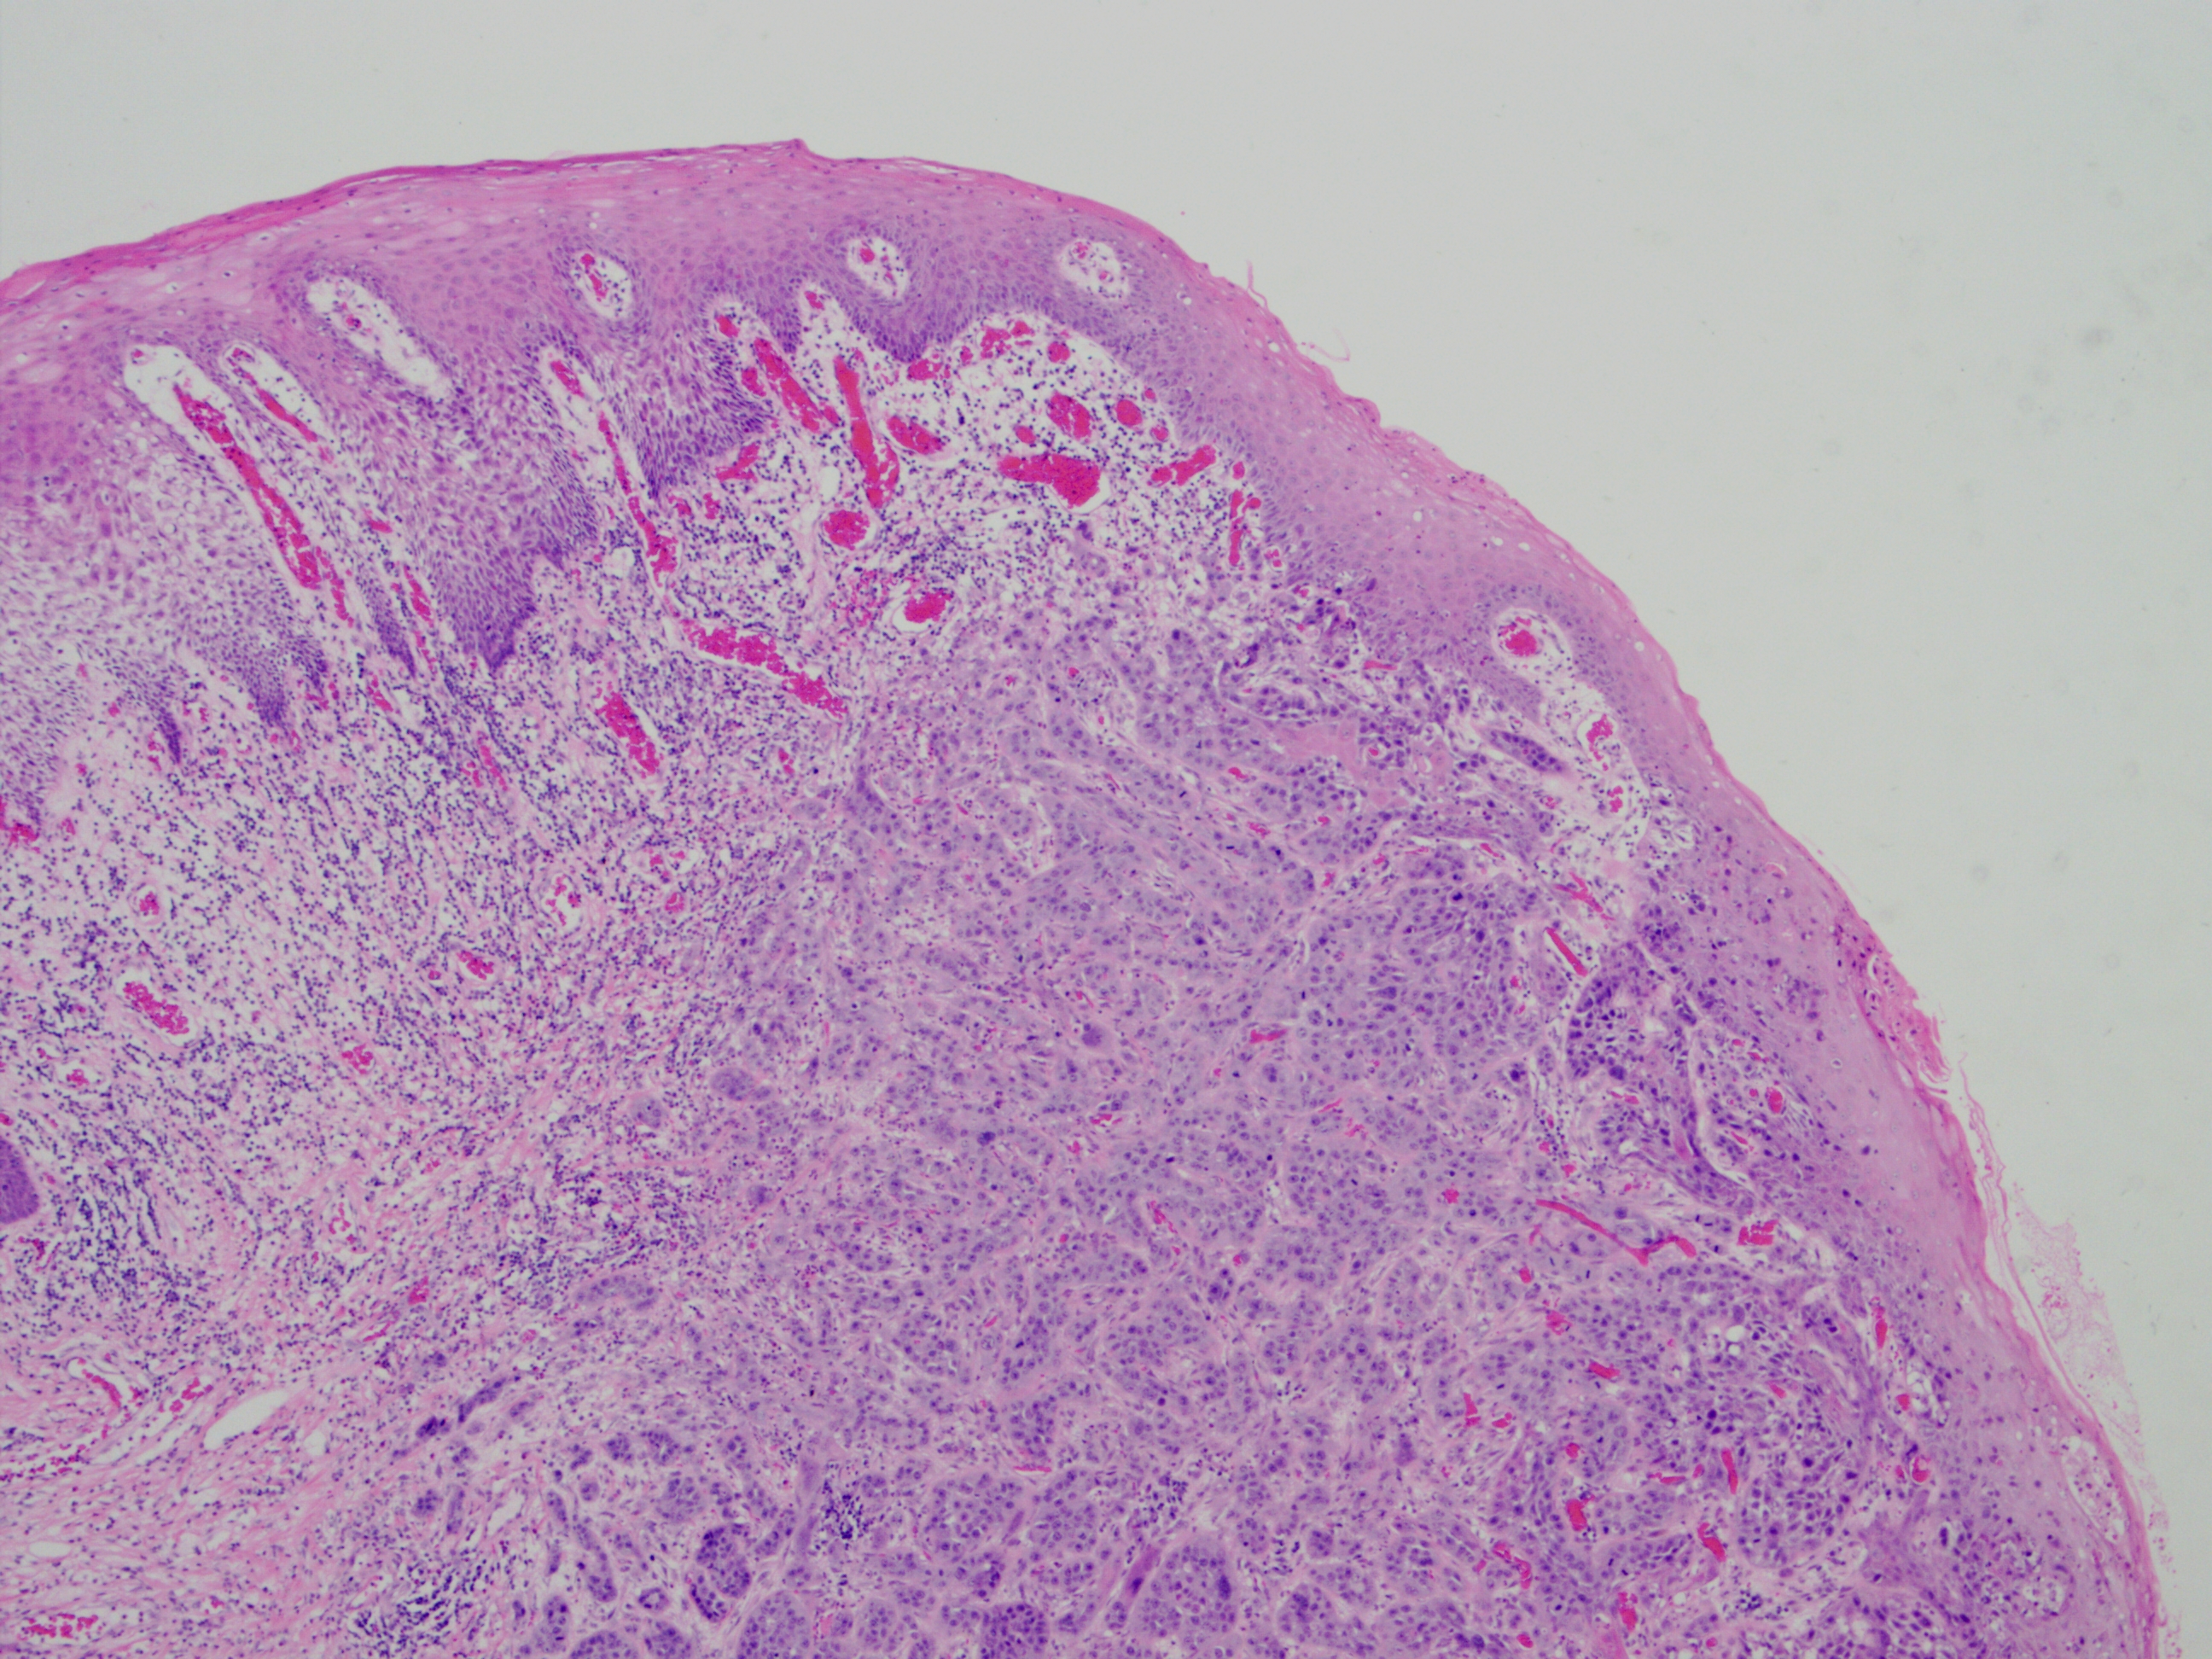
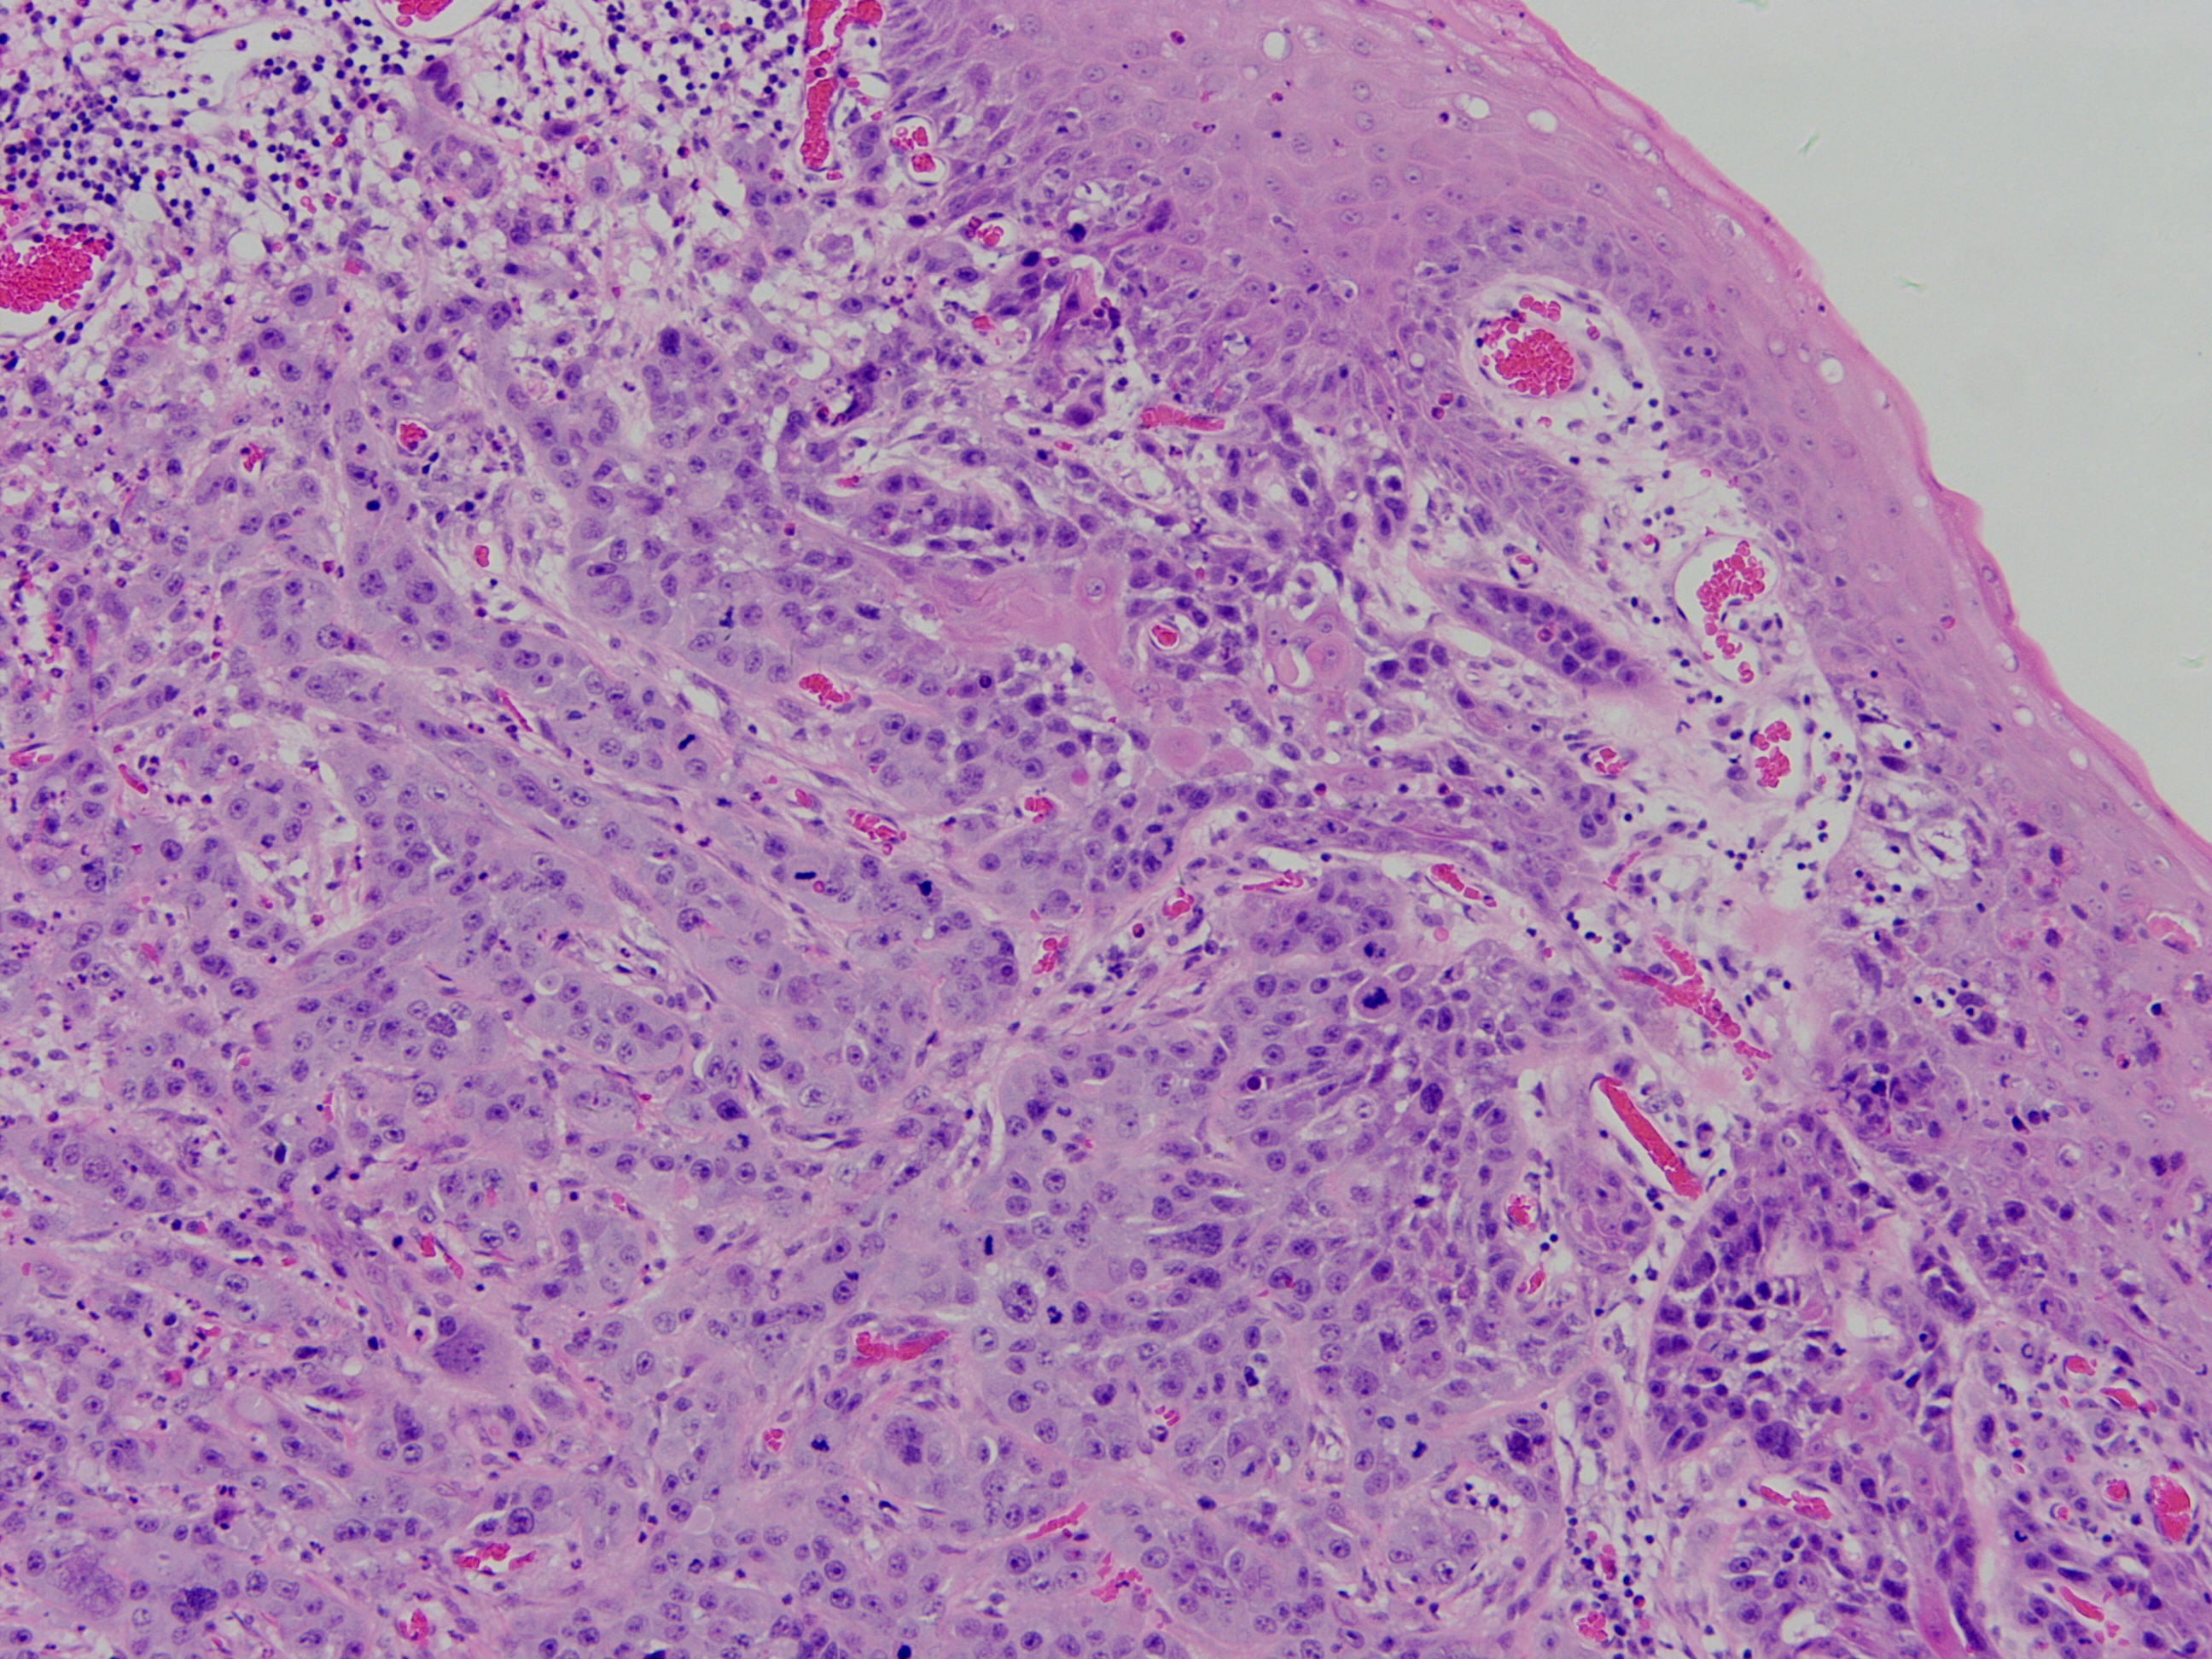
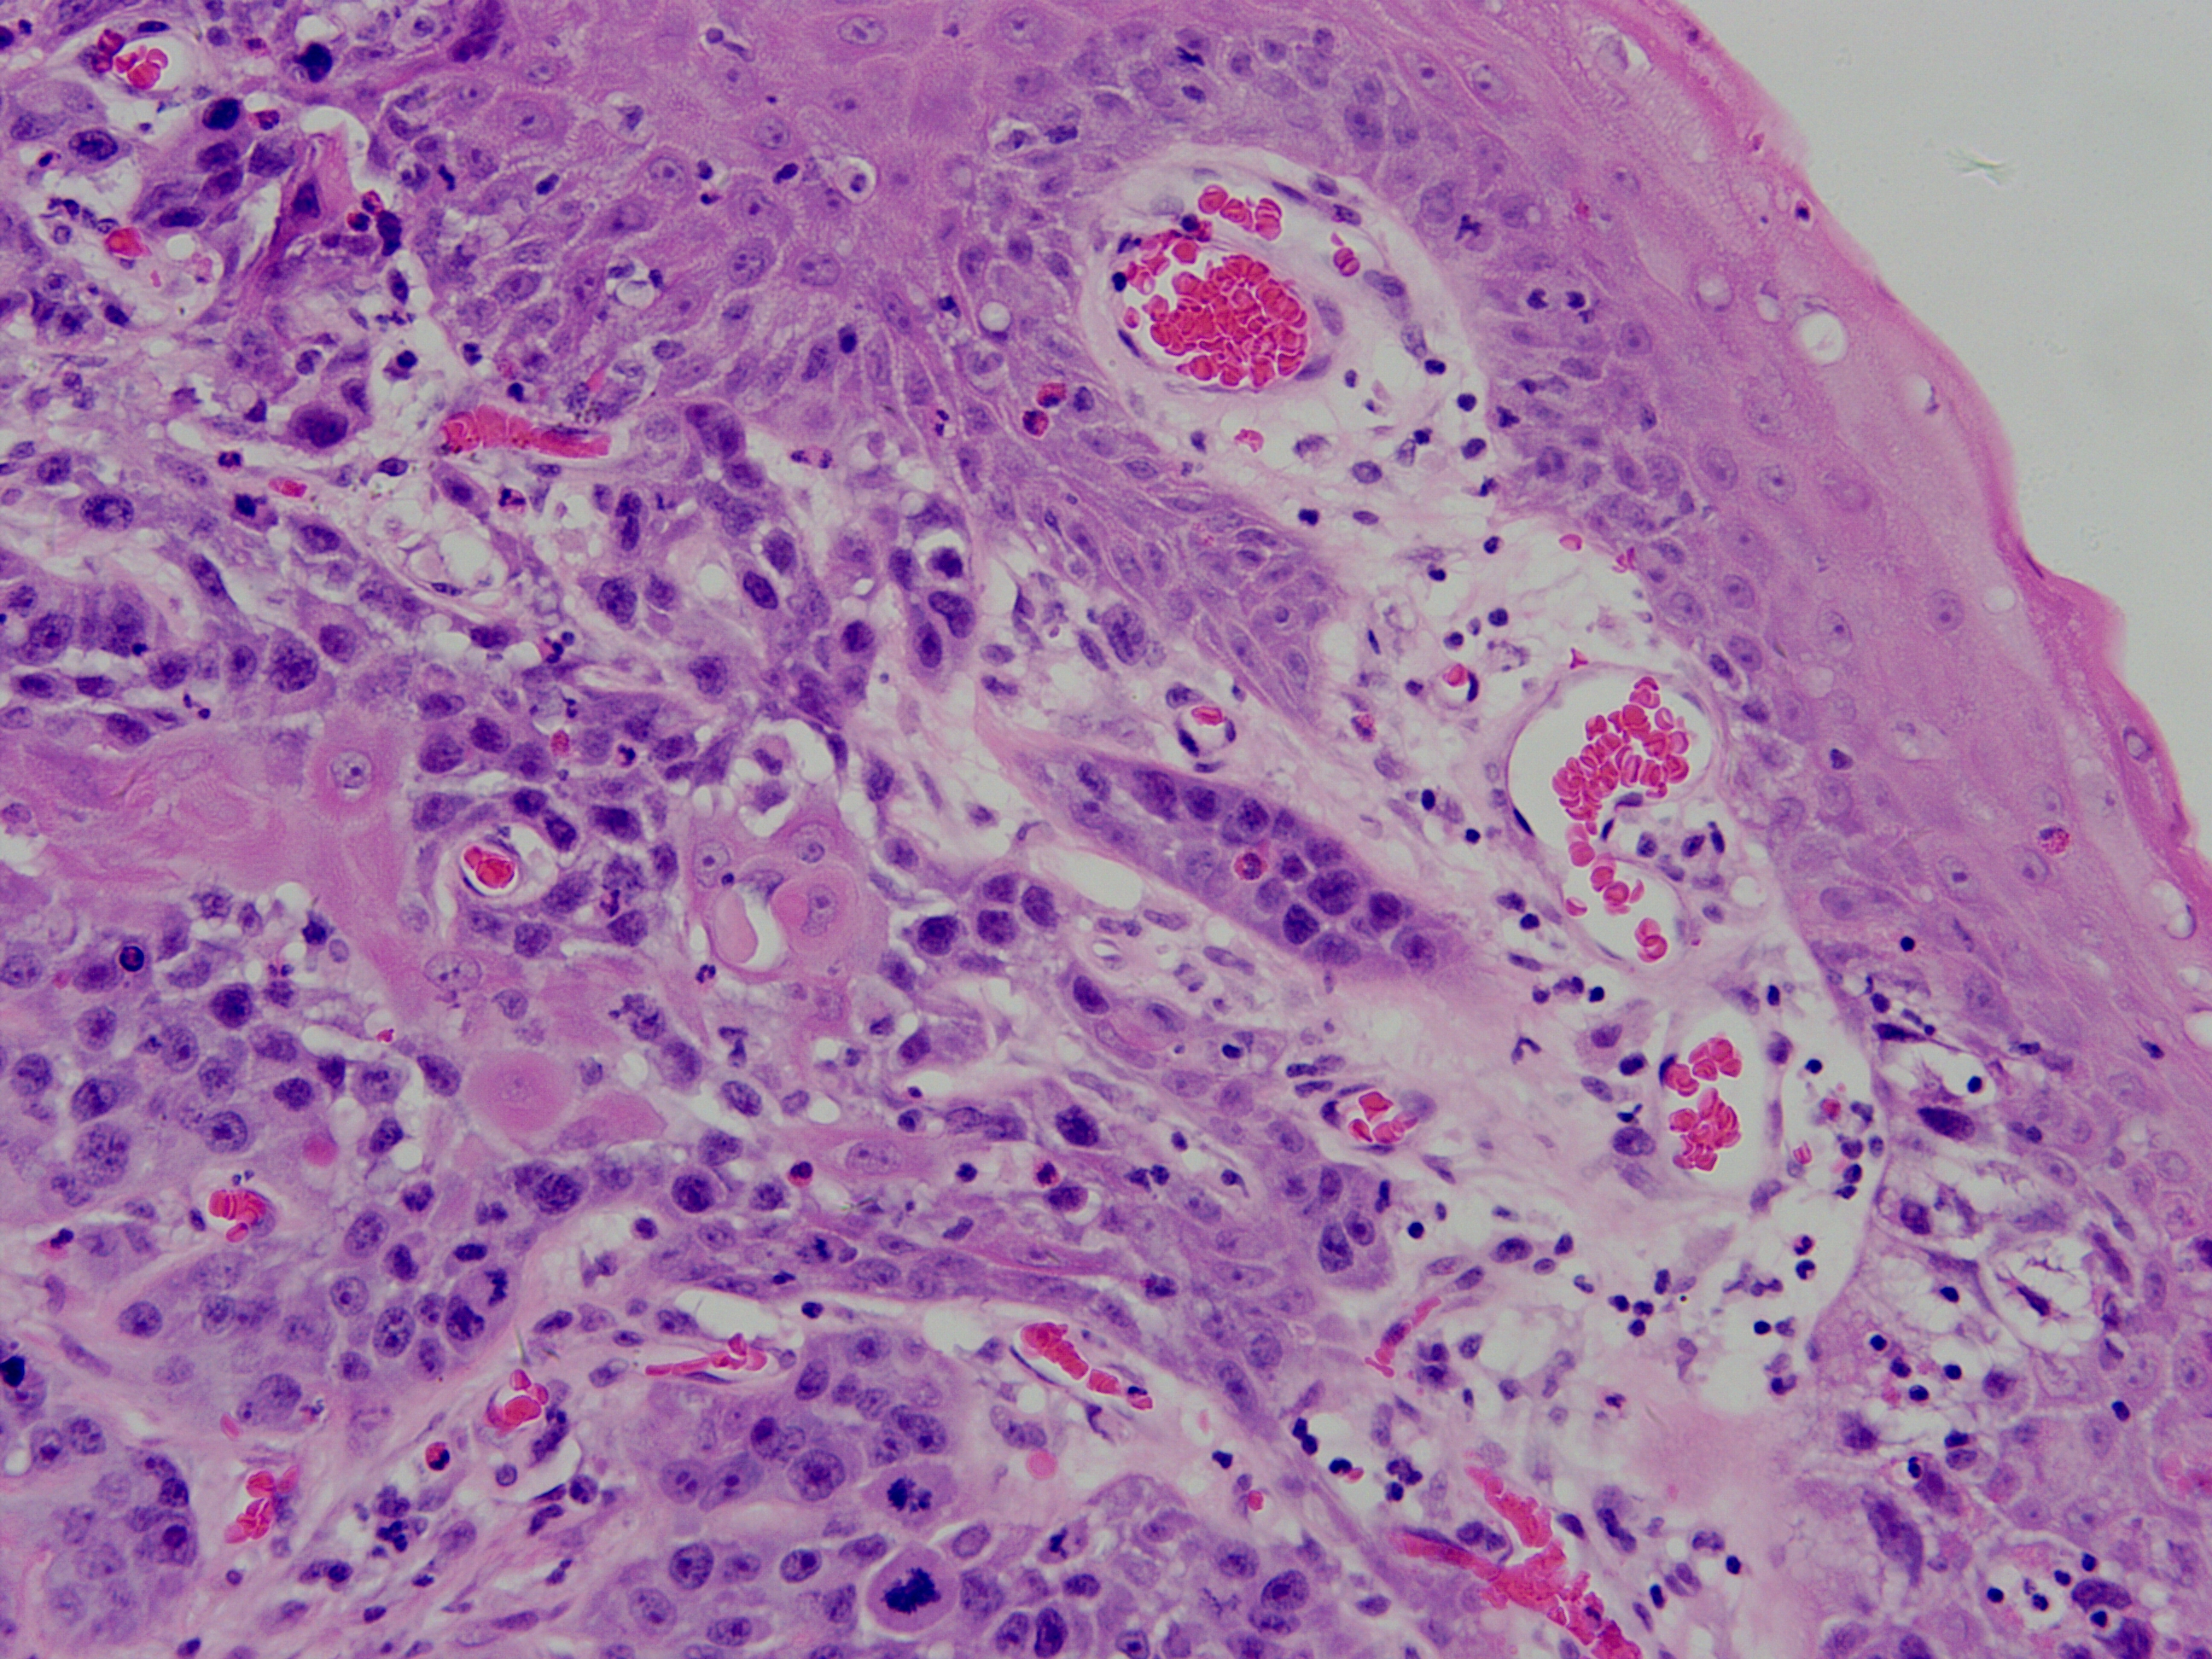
Formalin-fixed, paraffin-embedded tissue from the tongue, stained with H&E; three views of one area from the lesion at original magnifications of x40, x100 and x200, in that order.
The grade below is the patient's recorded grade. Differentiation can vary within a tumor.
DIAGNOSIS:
Oral squamous cell carcinoma, poorly differentiated.